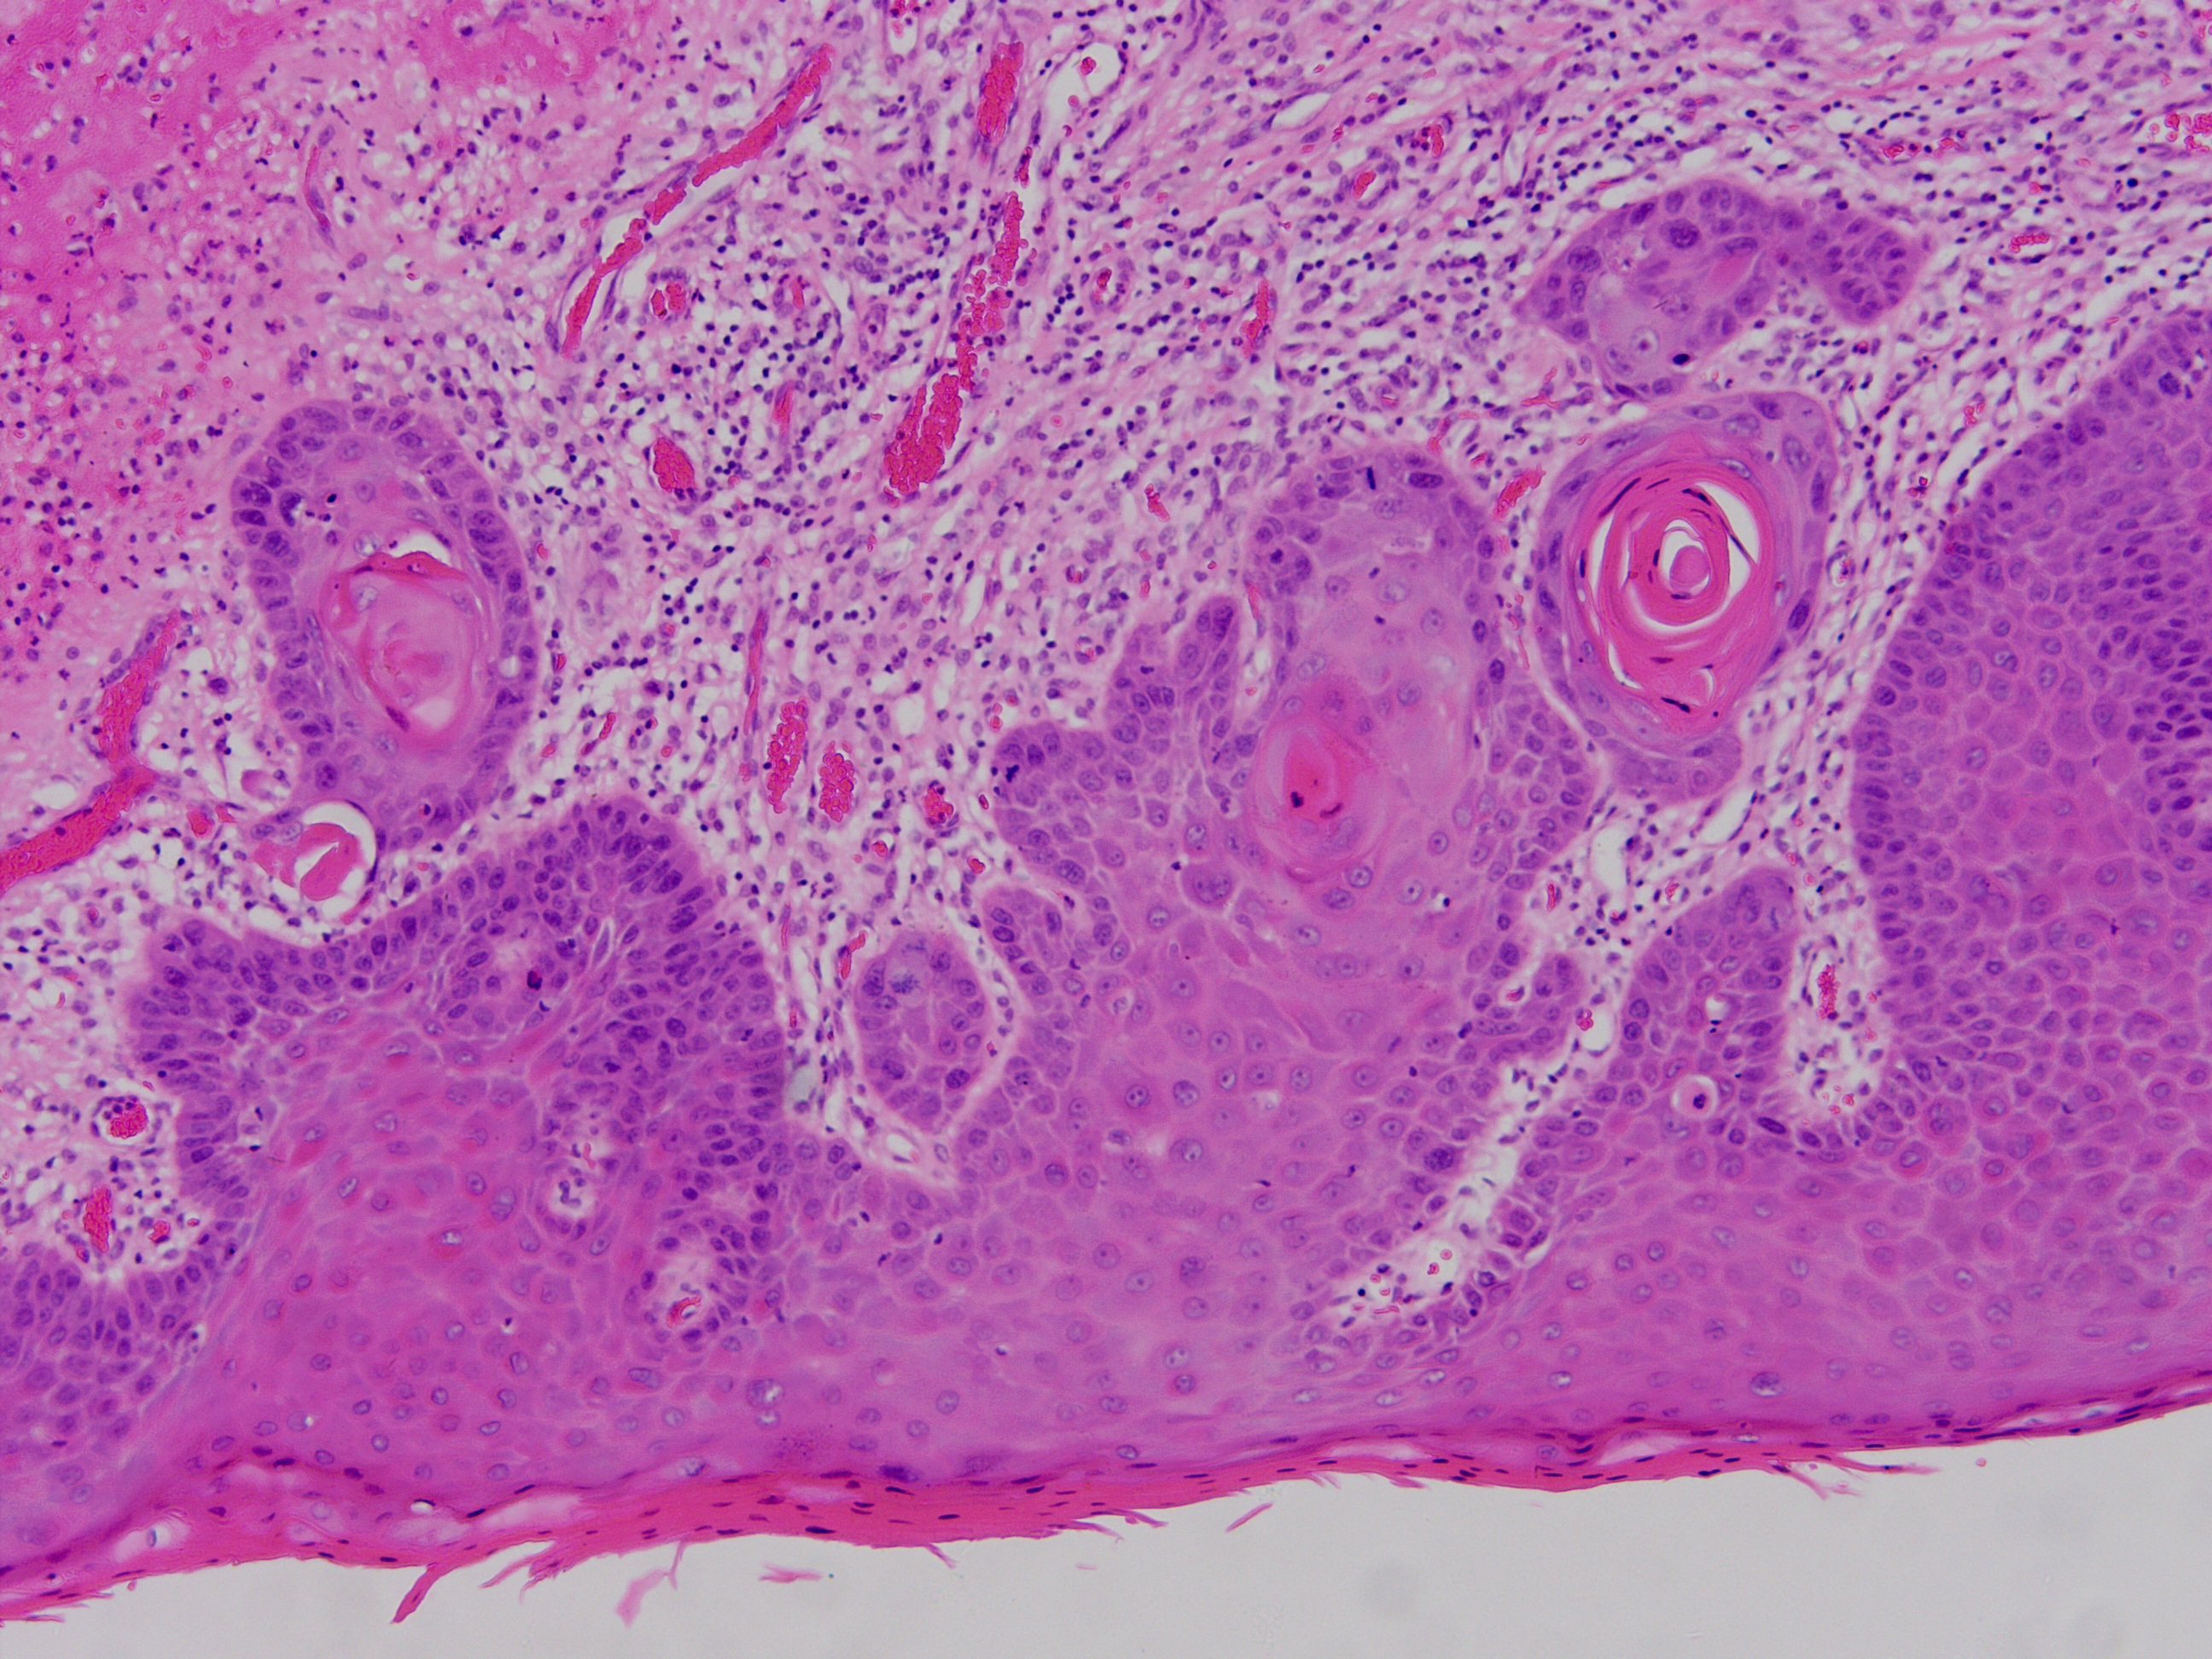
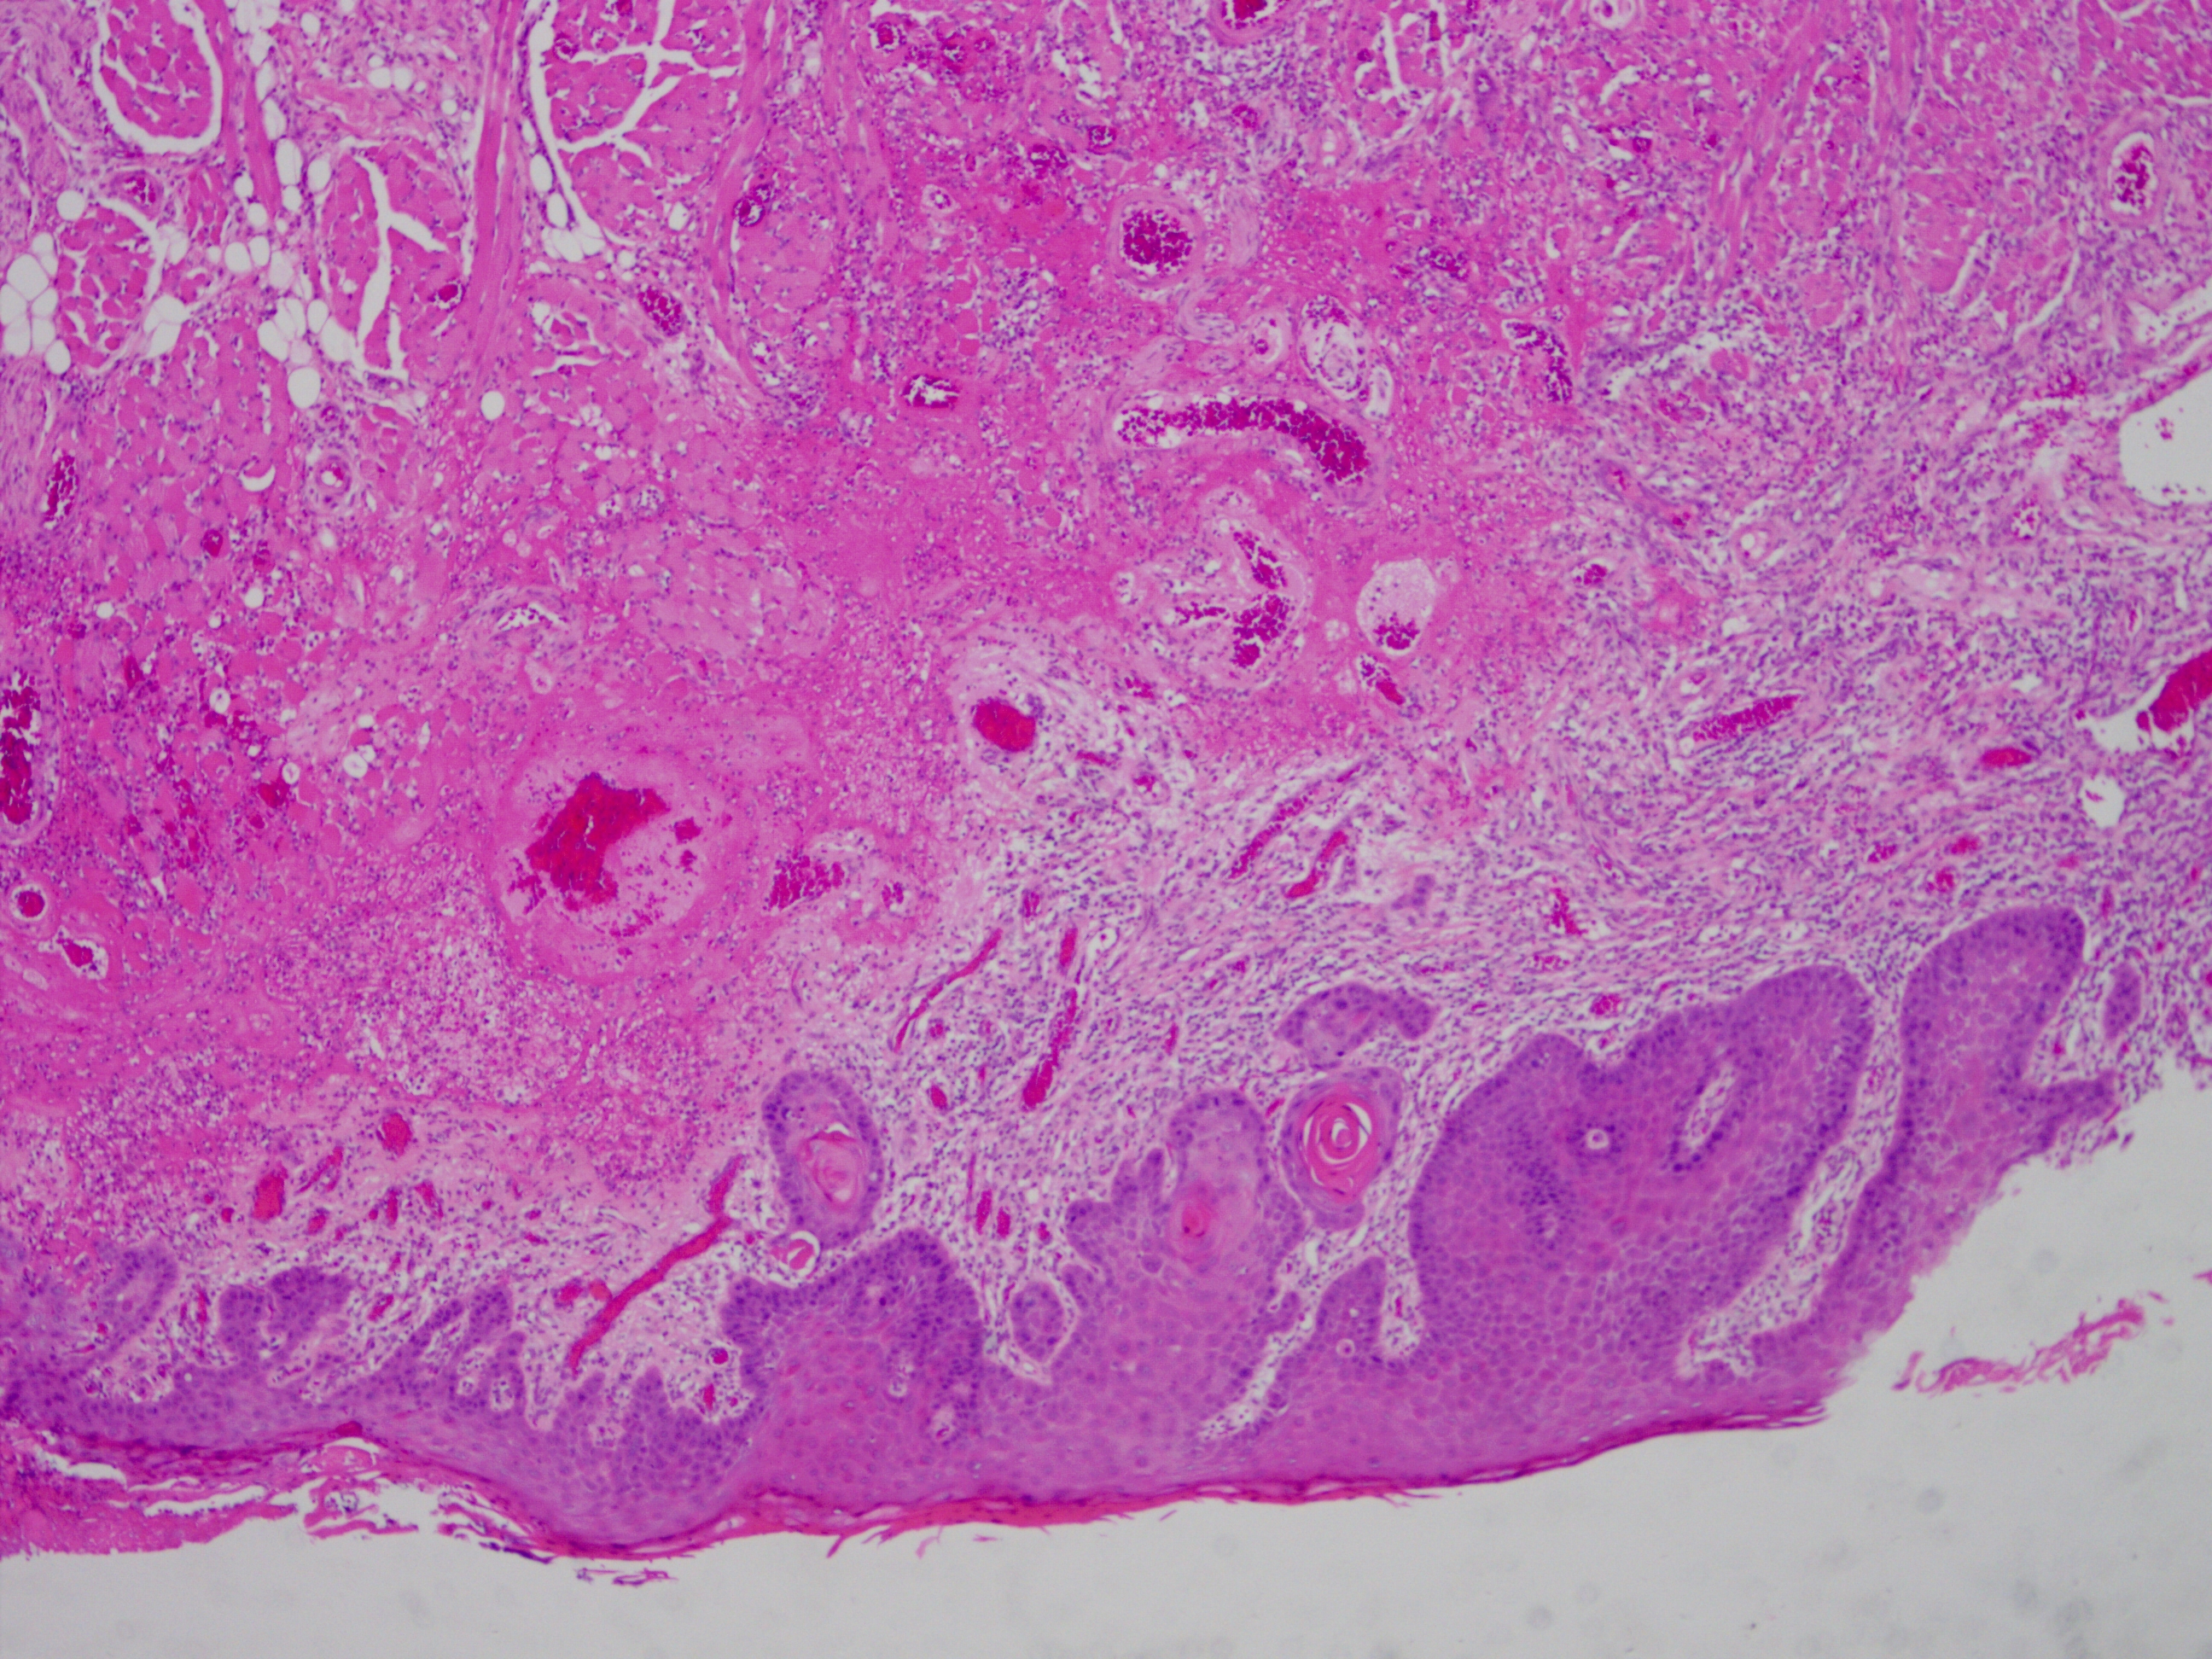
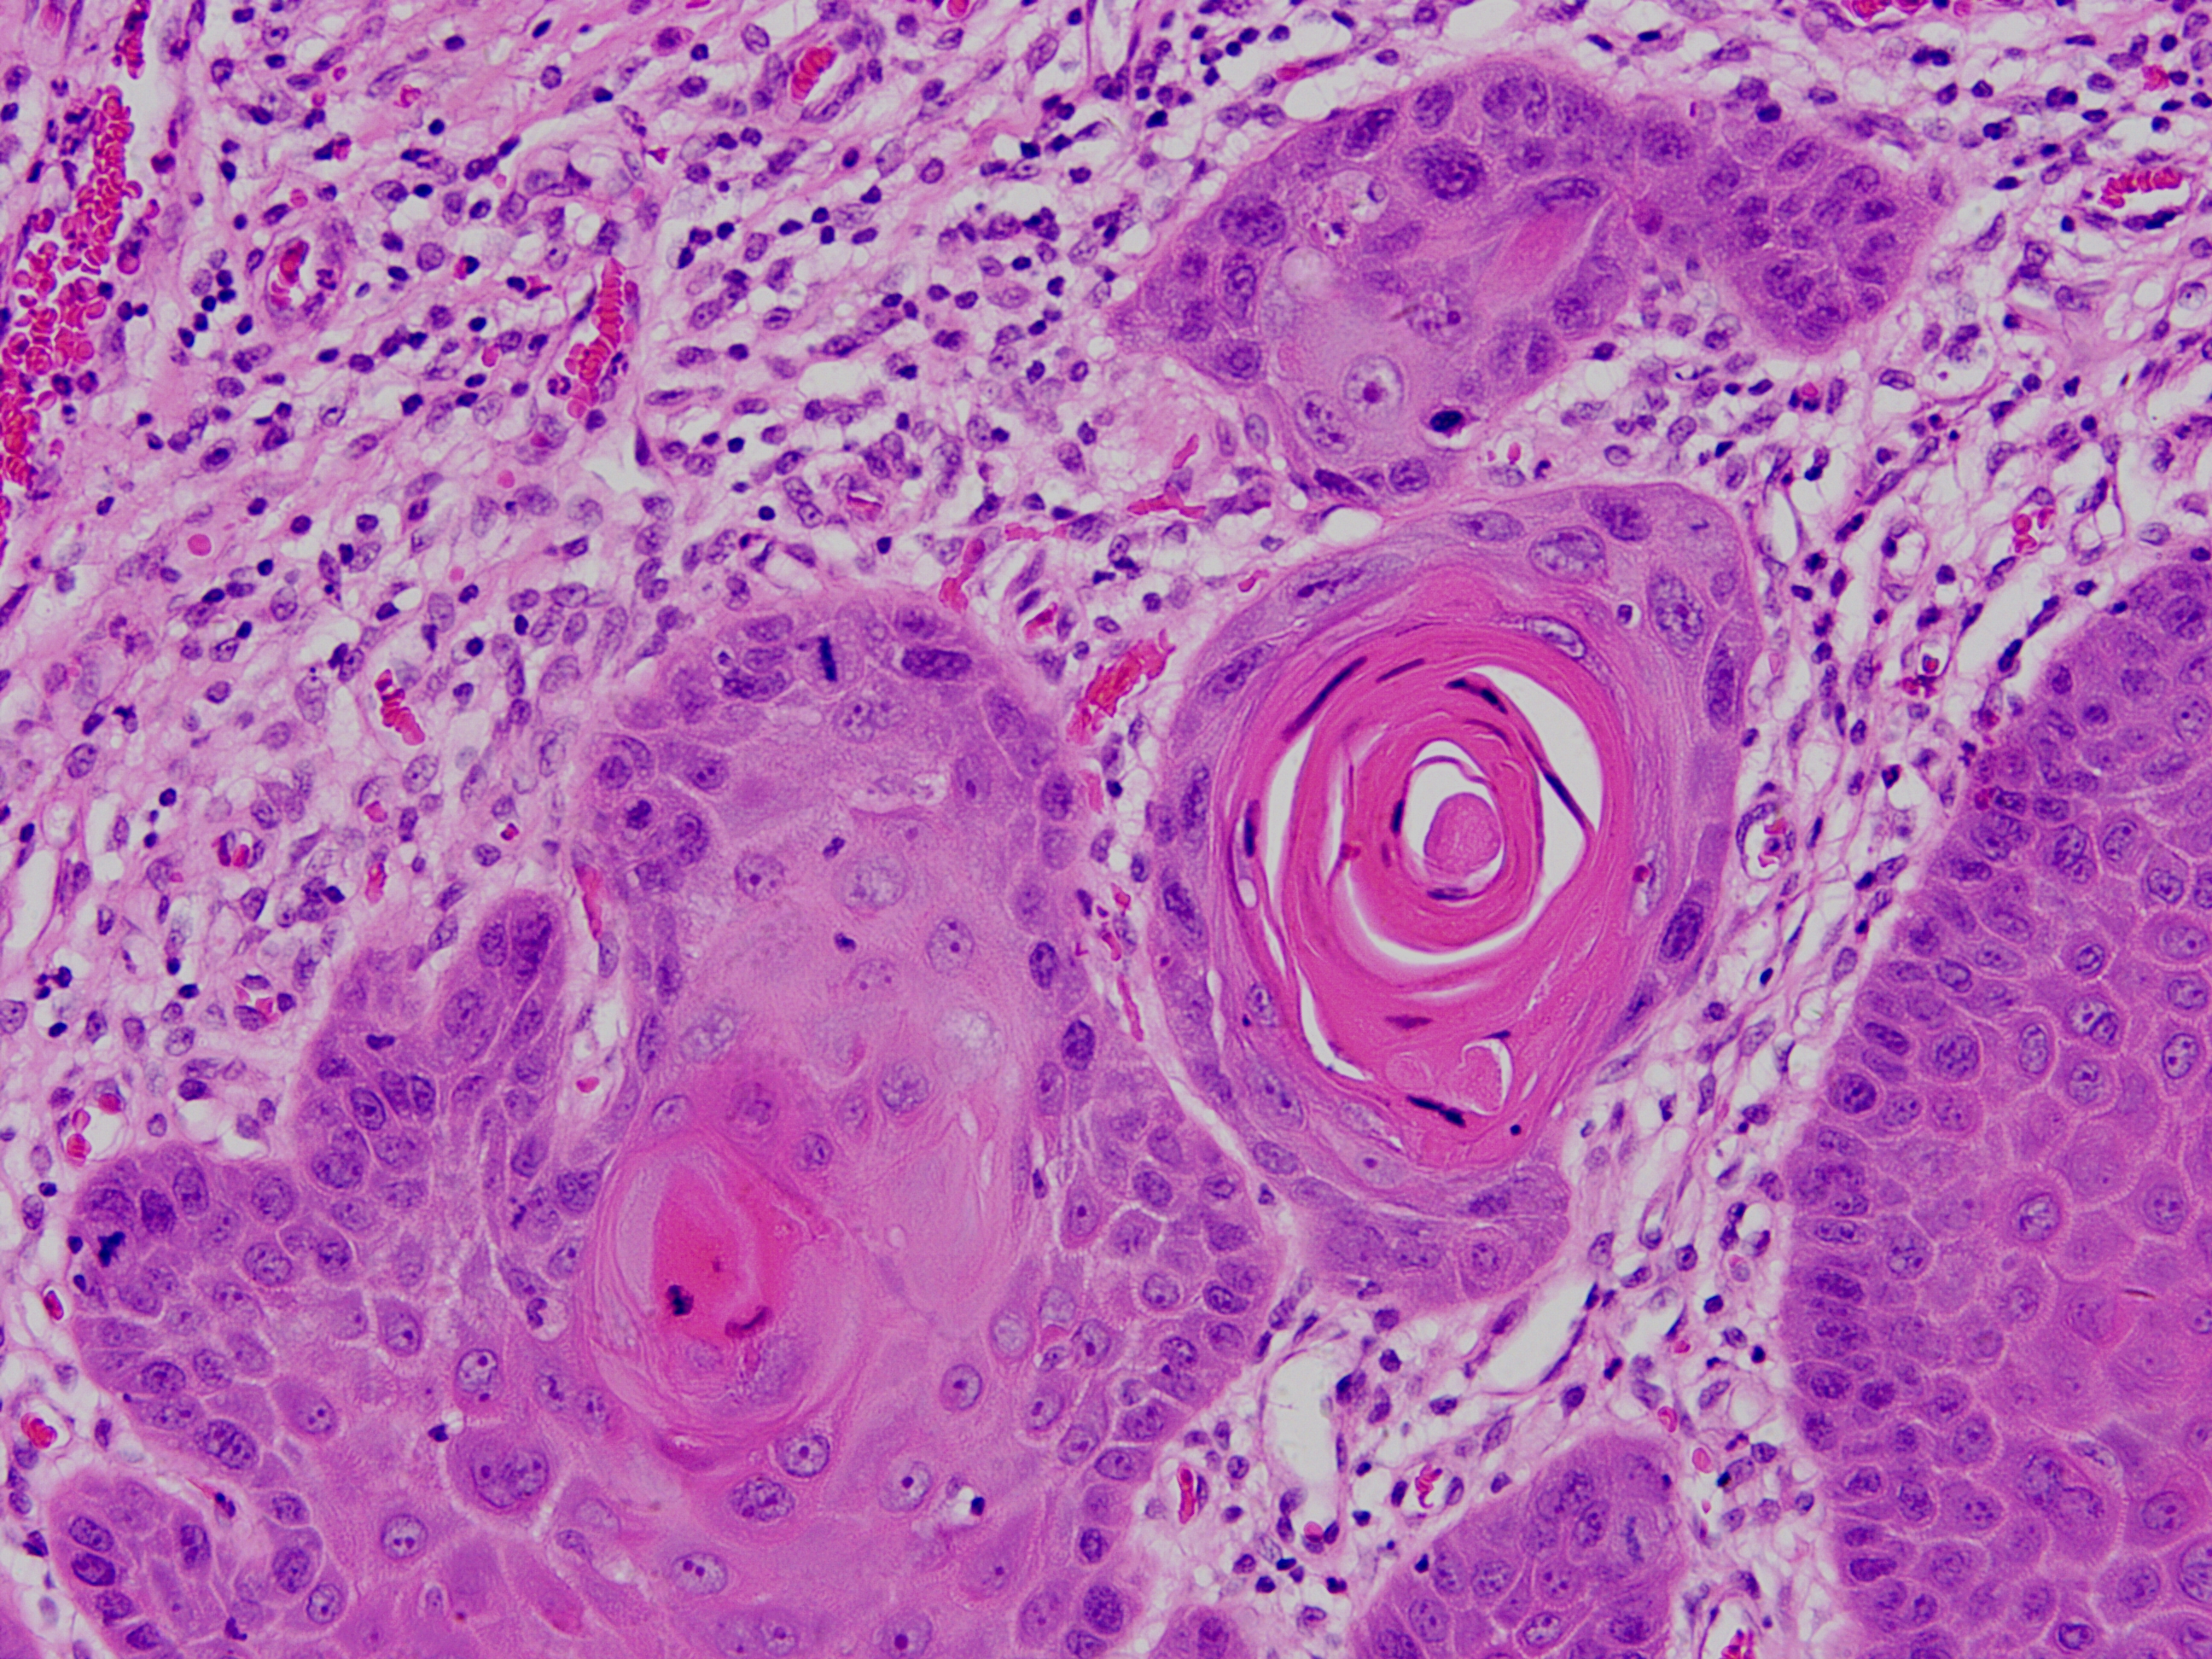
H&E-stained tissue from a patient who had surgery for a lesion of the tongue. The photos show the center of the lesion using 10x, 4x and 20x objectives, in that order.
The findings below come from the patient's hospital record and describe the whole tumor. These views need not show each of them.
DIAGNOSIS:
Well differentiated squamous cell carcinoma (G1).
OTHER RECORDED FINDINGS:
The record does not list perineural invasion (PNI), vascular invasion or regional lymph node metastasis. The record gives the surgical margin as clear of tumor.